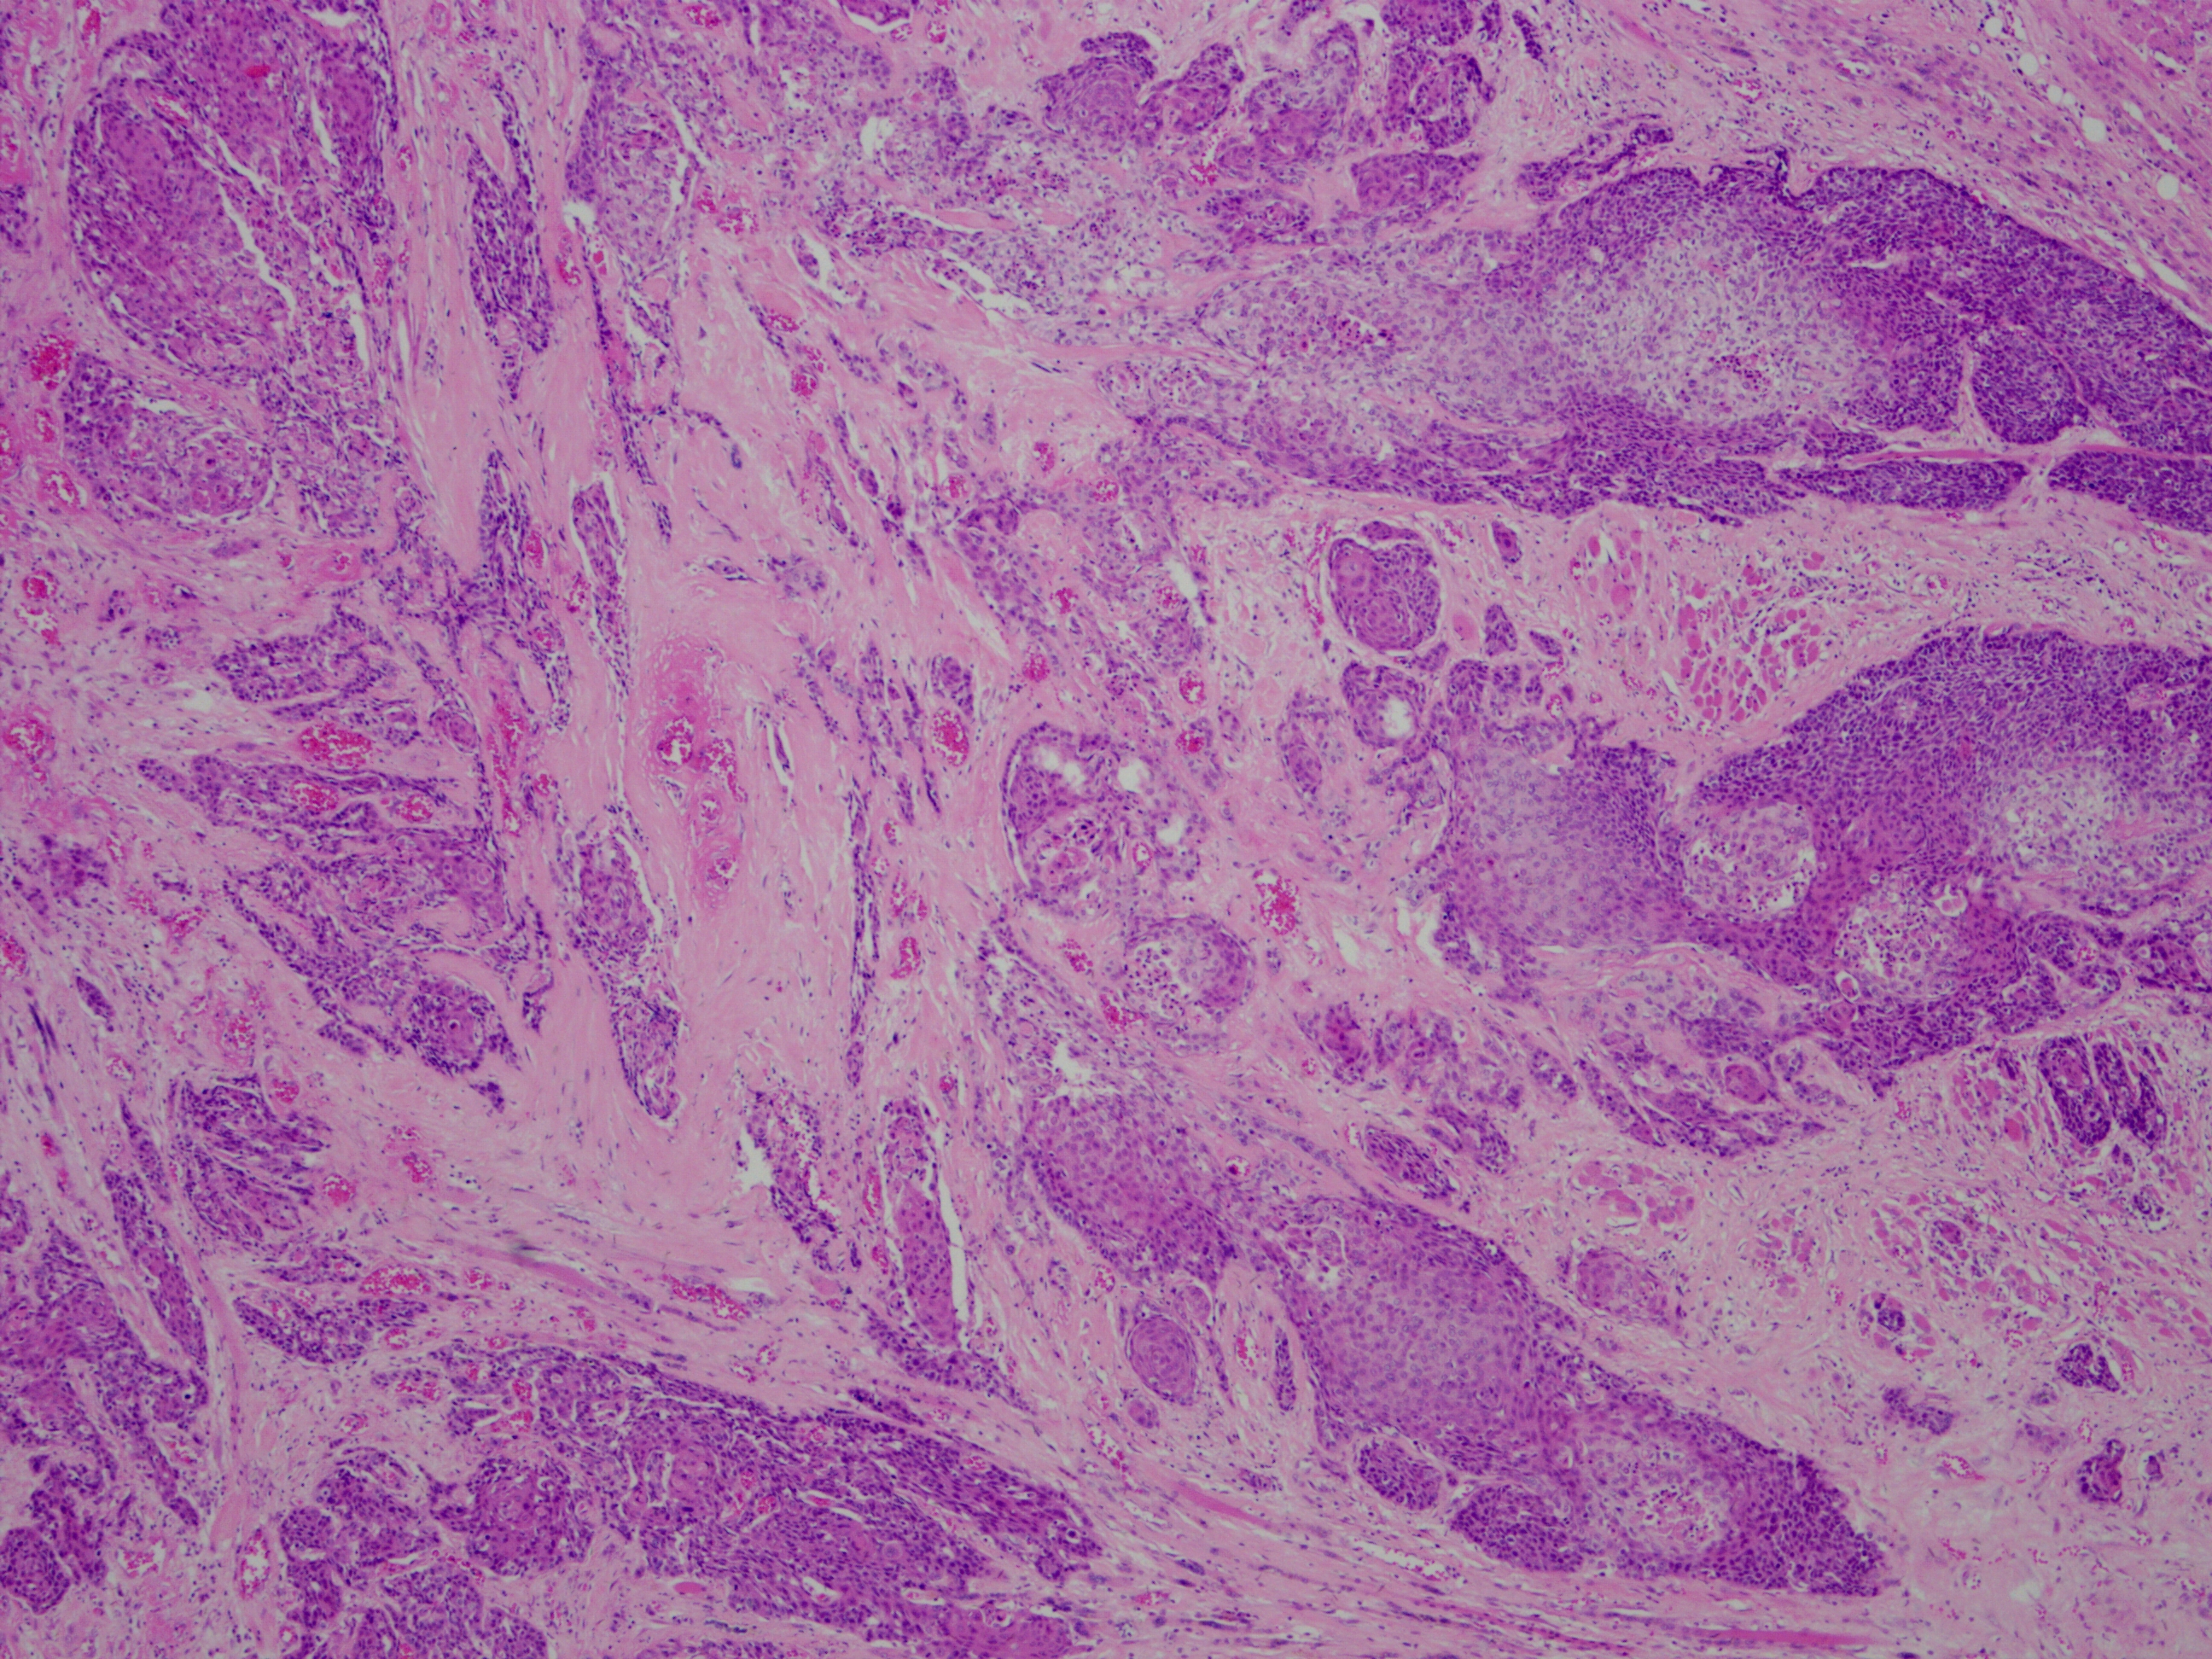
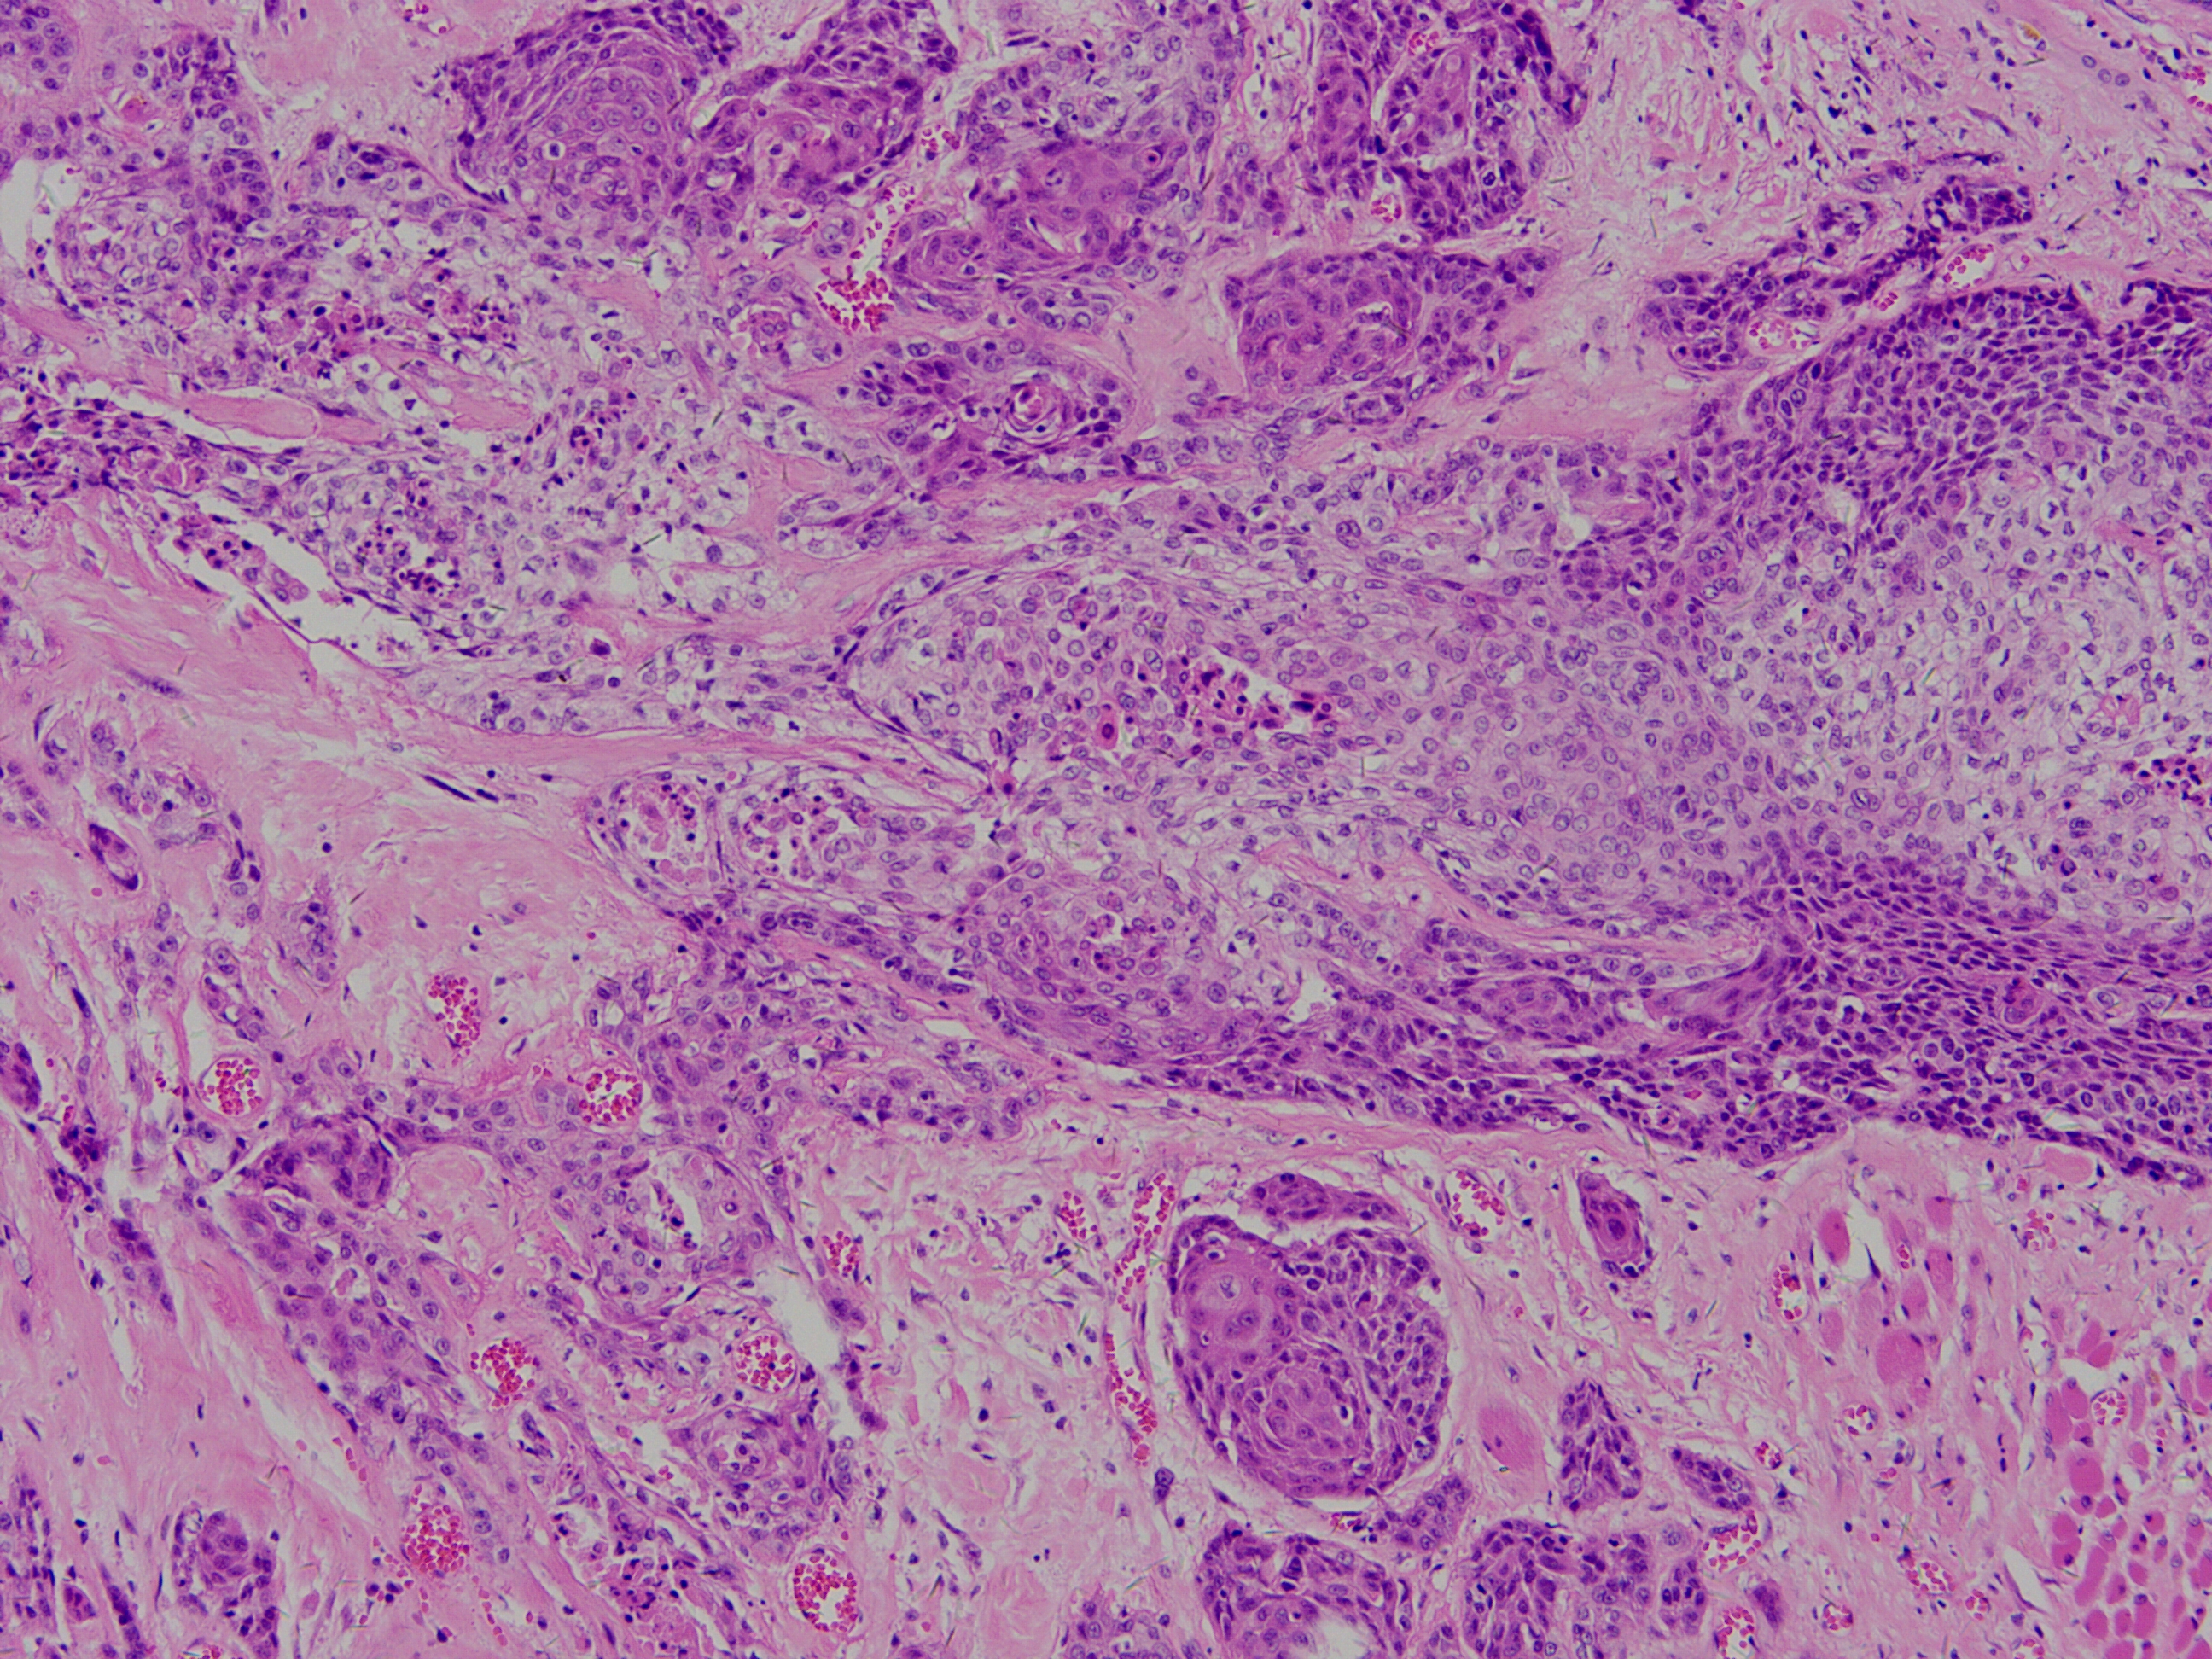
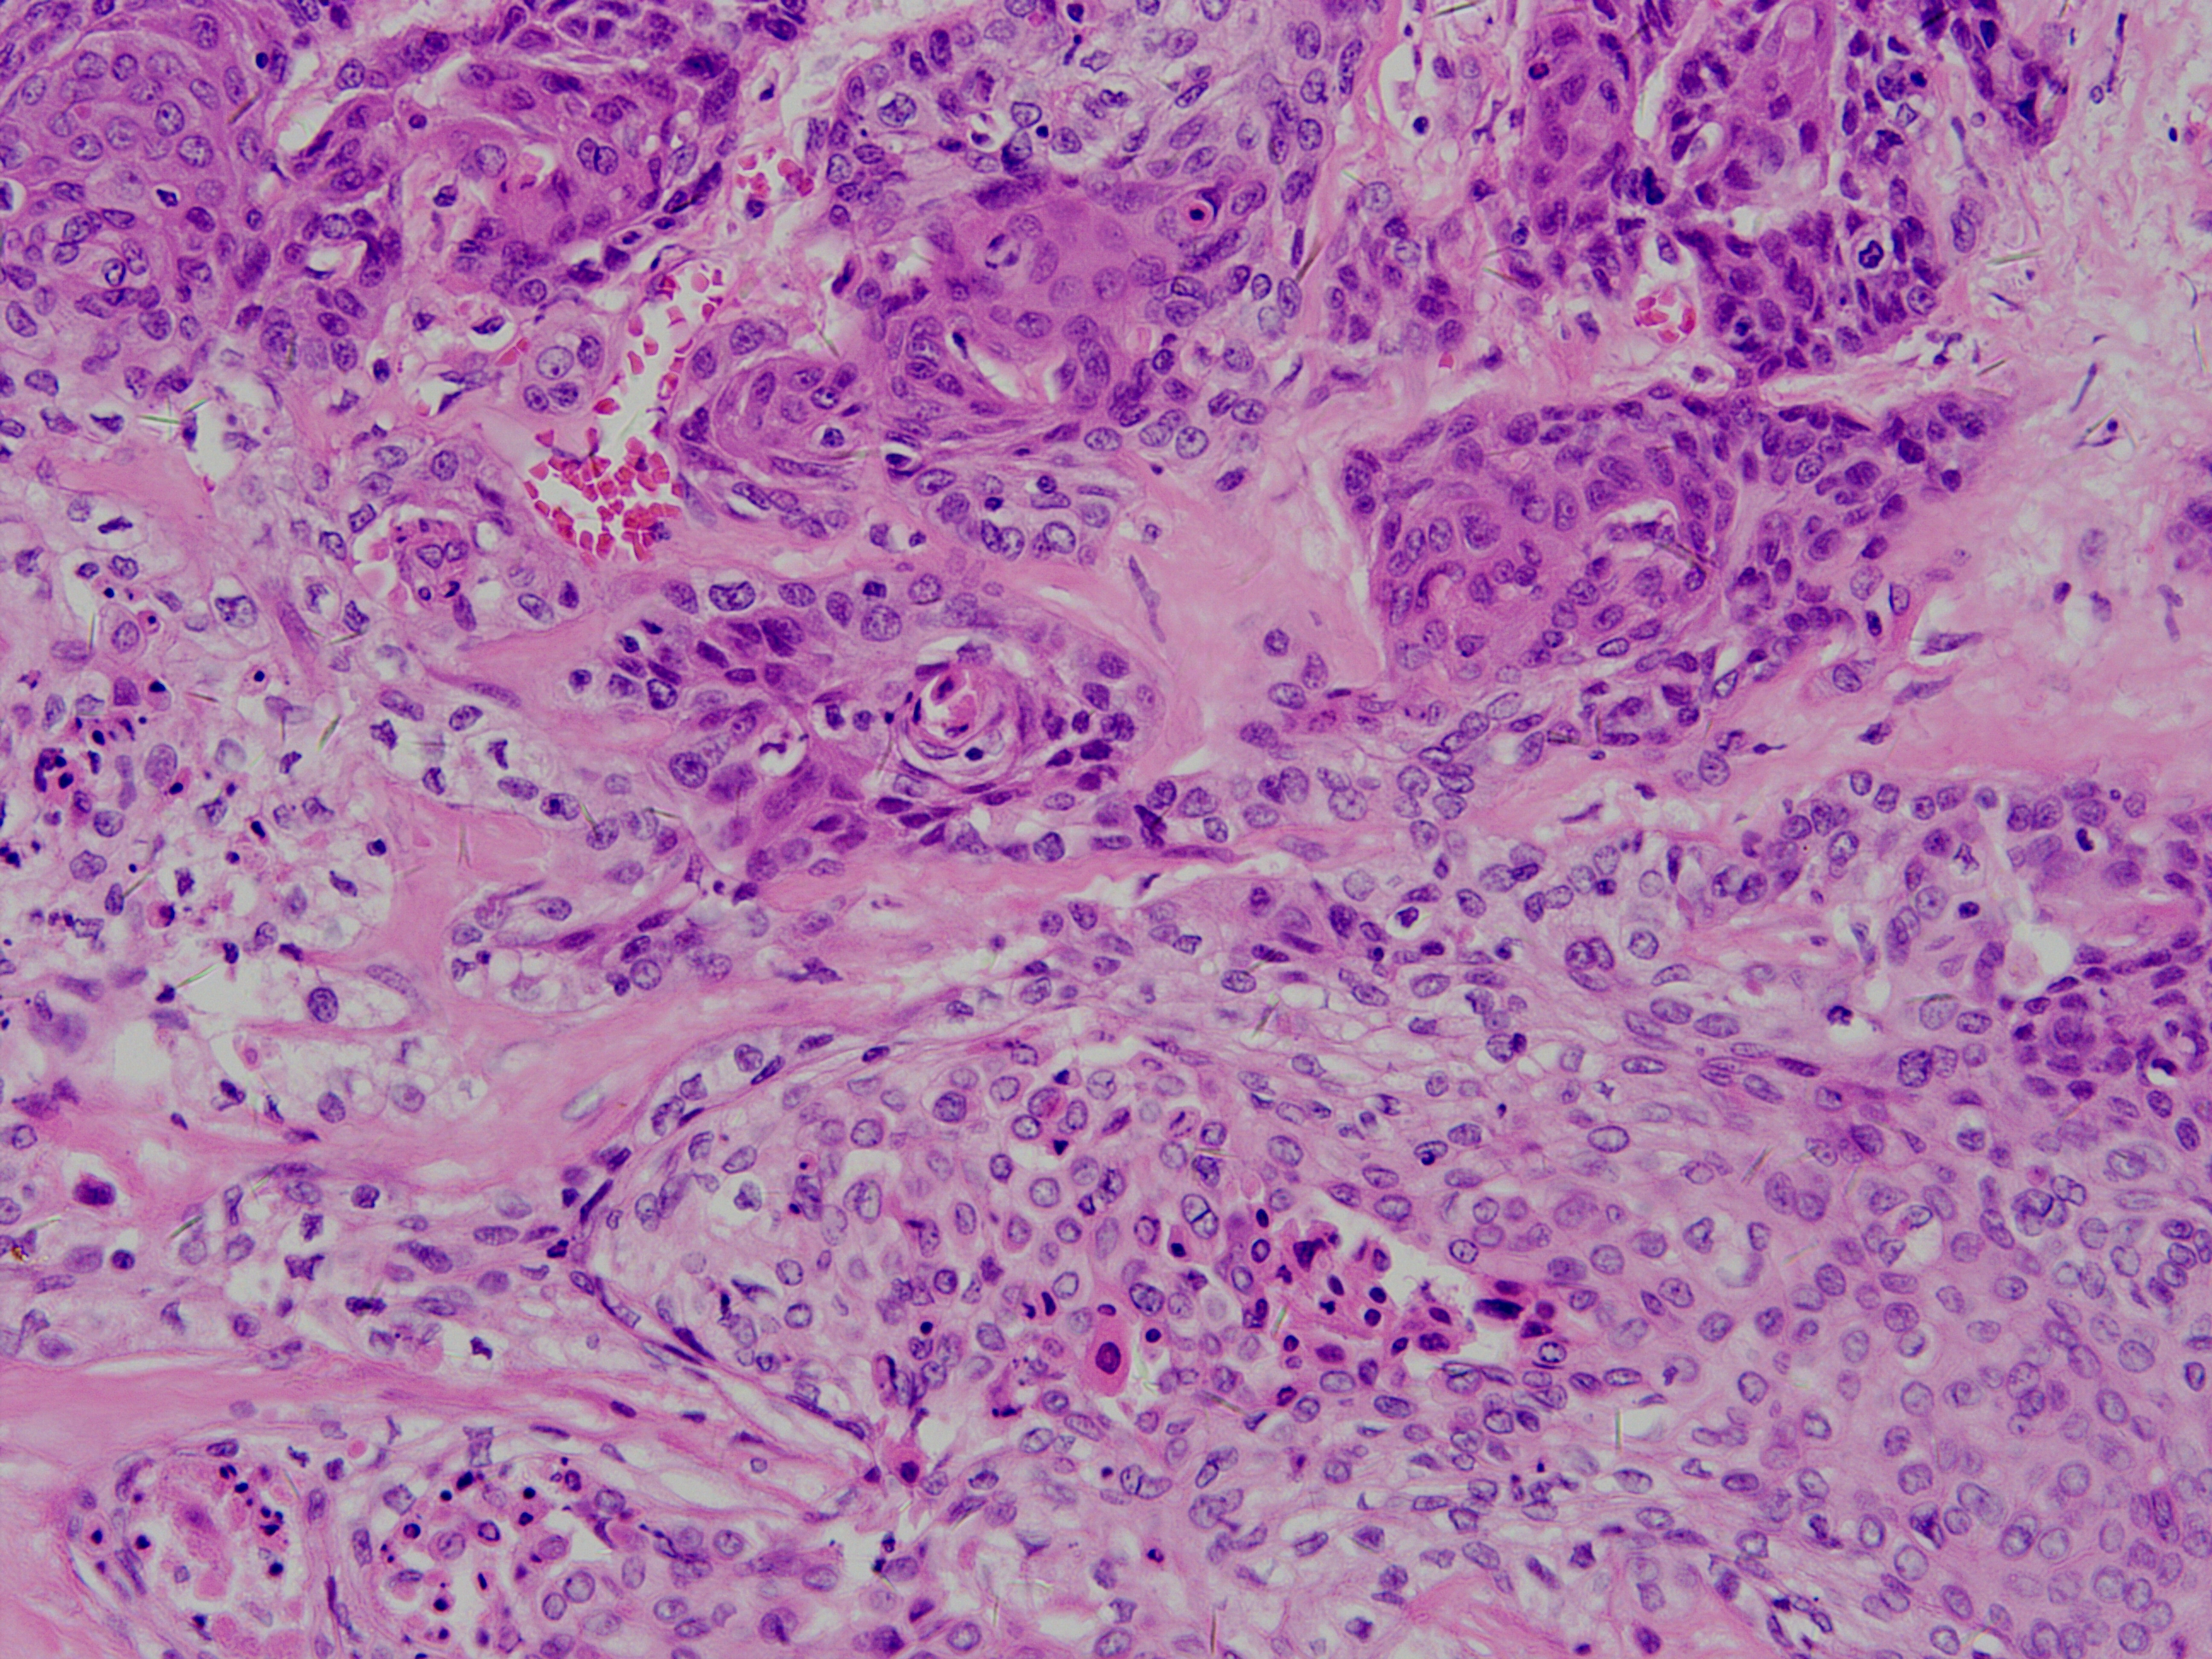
Histology of a lesion of the tongue (H&E). The pathologist photographed the tumor core with objectives of 4×, 10× and 20×, in that order.
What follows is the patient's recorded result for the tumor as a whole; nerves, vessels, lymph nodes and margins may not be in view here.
Diagnosis: oral squamous cell carcinoma
Differentiation: moderately differentiated
Perineural invasion (PNI): present
Vascular invasion: present
Metastasis to head and neck lymph nodes: not recorded
Surgical margin: clear of tumor